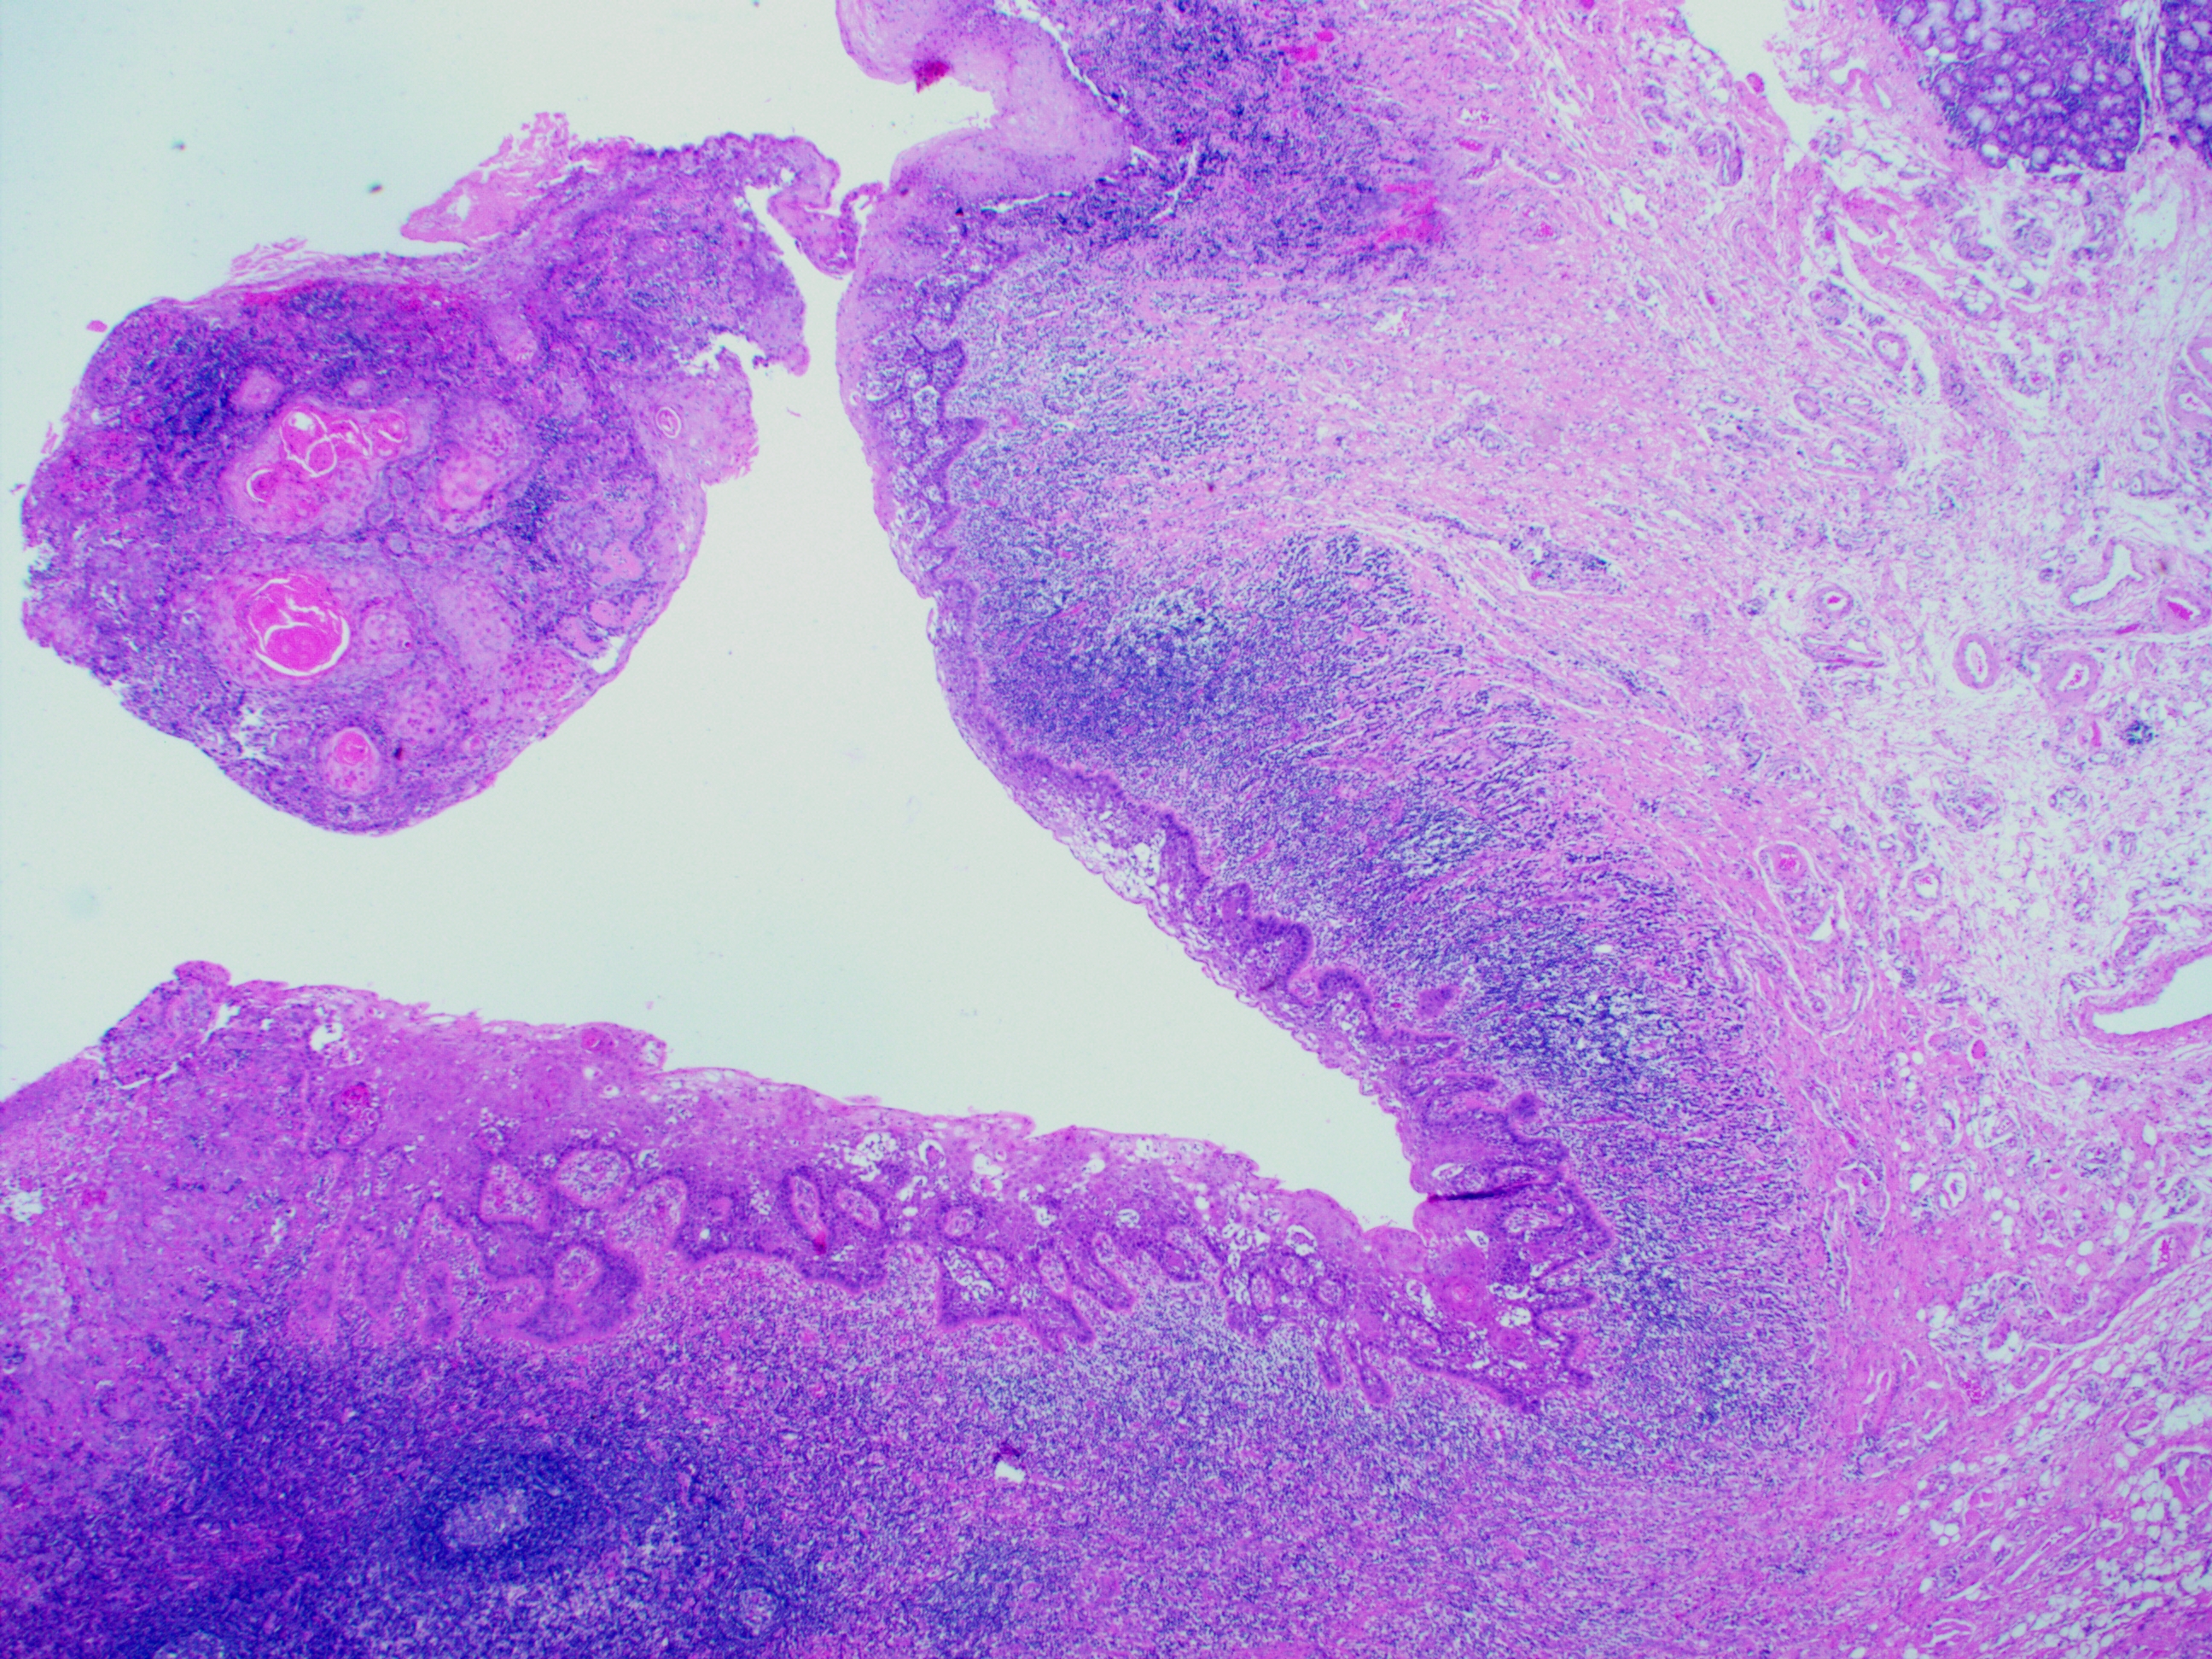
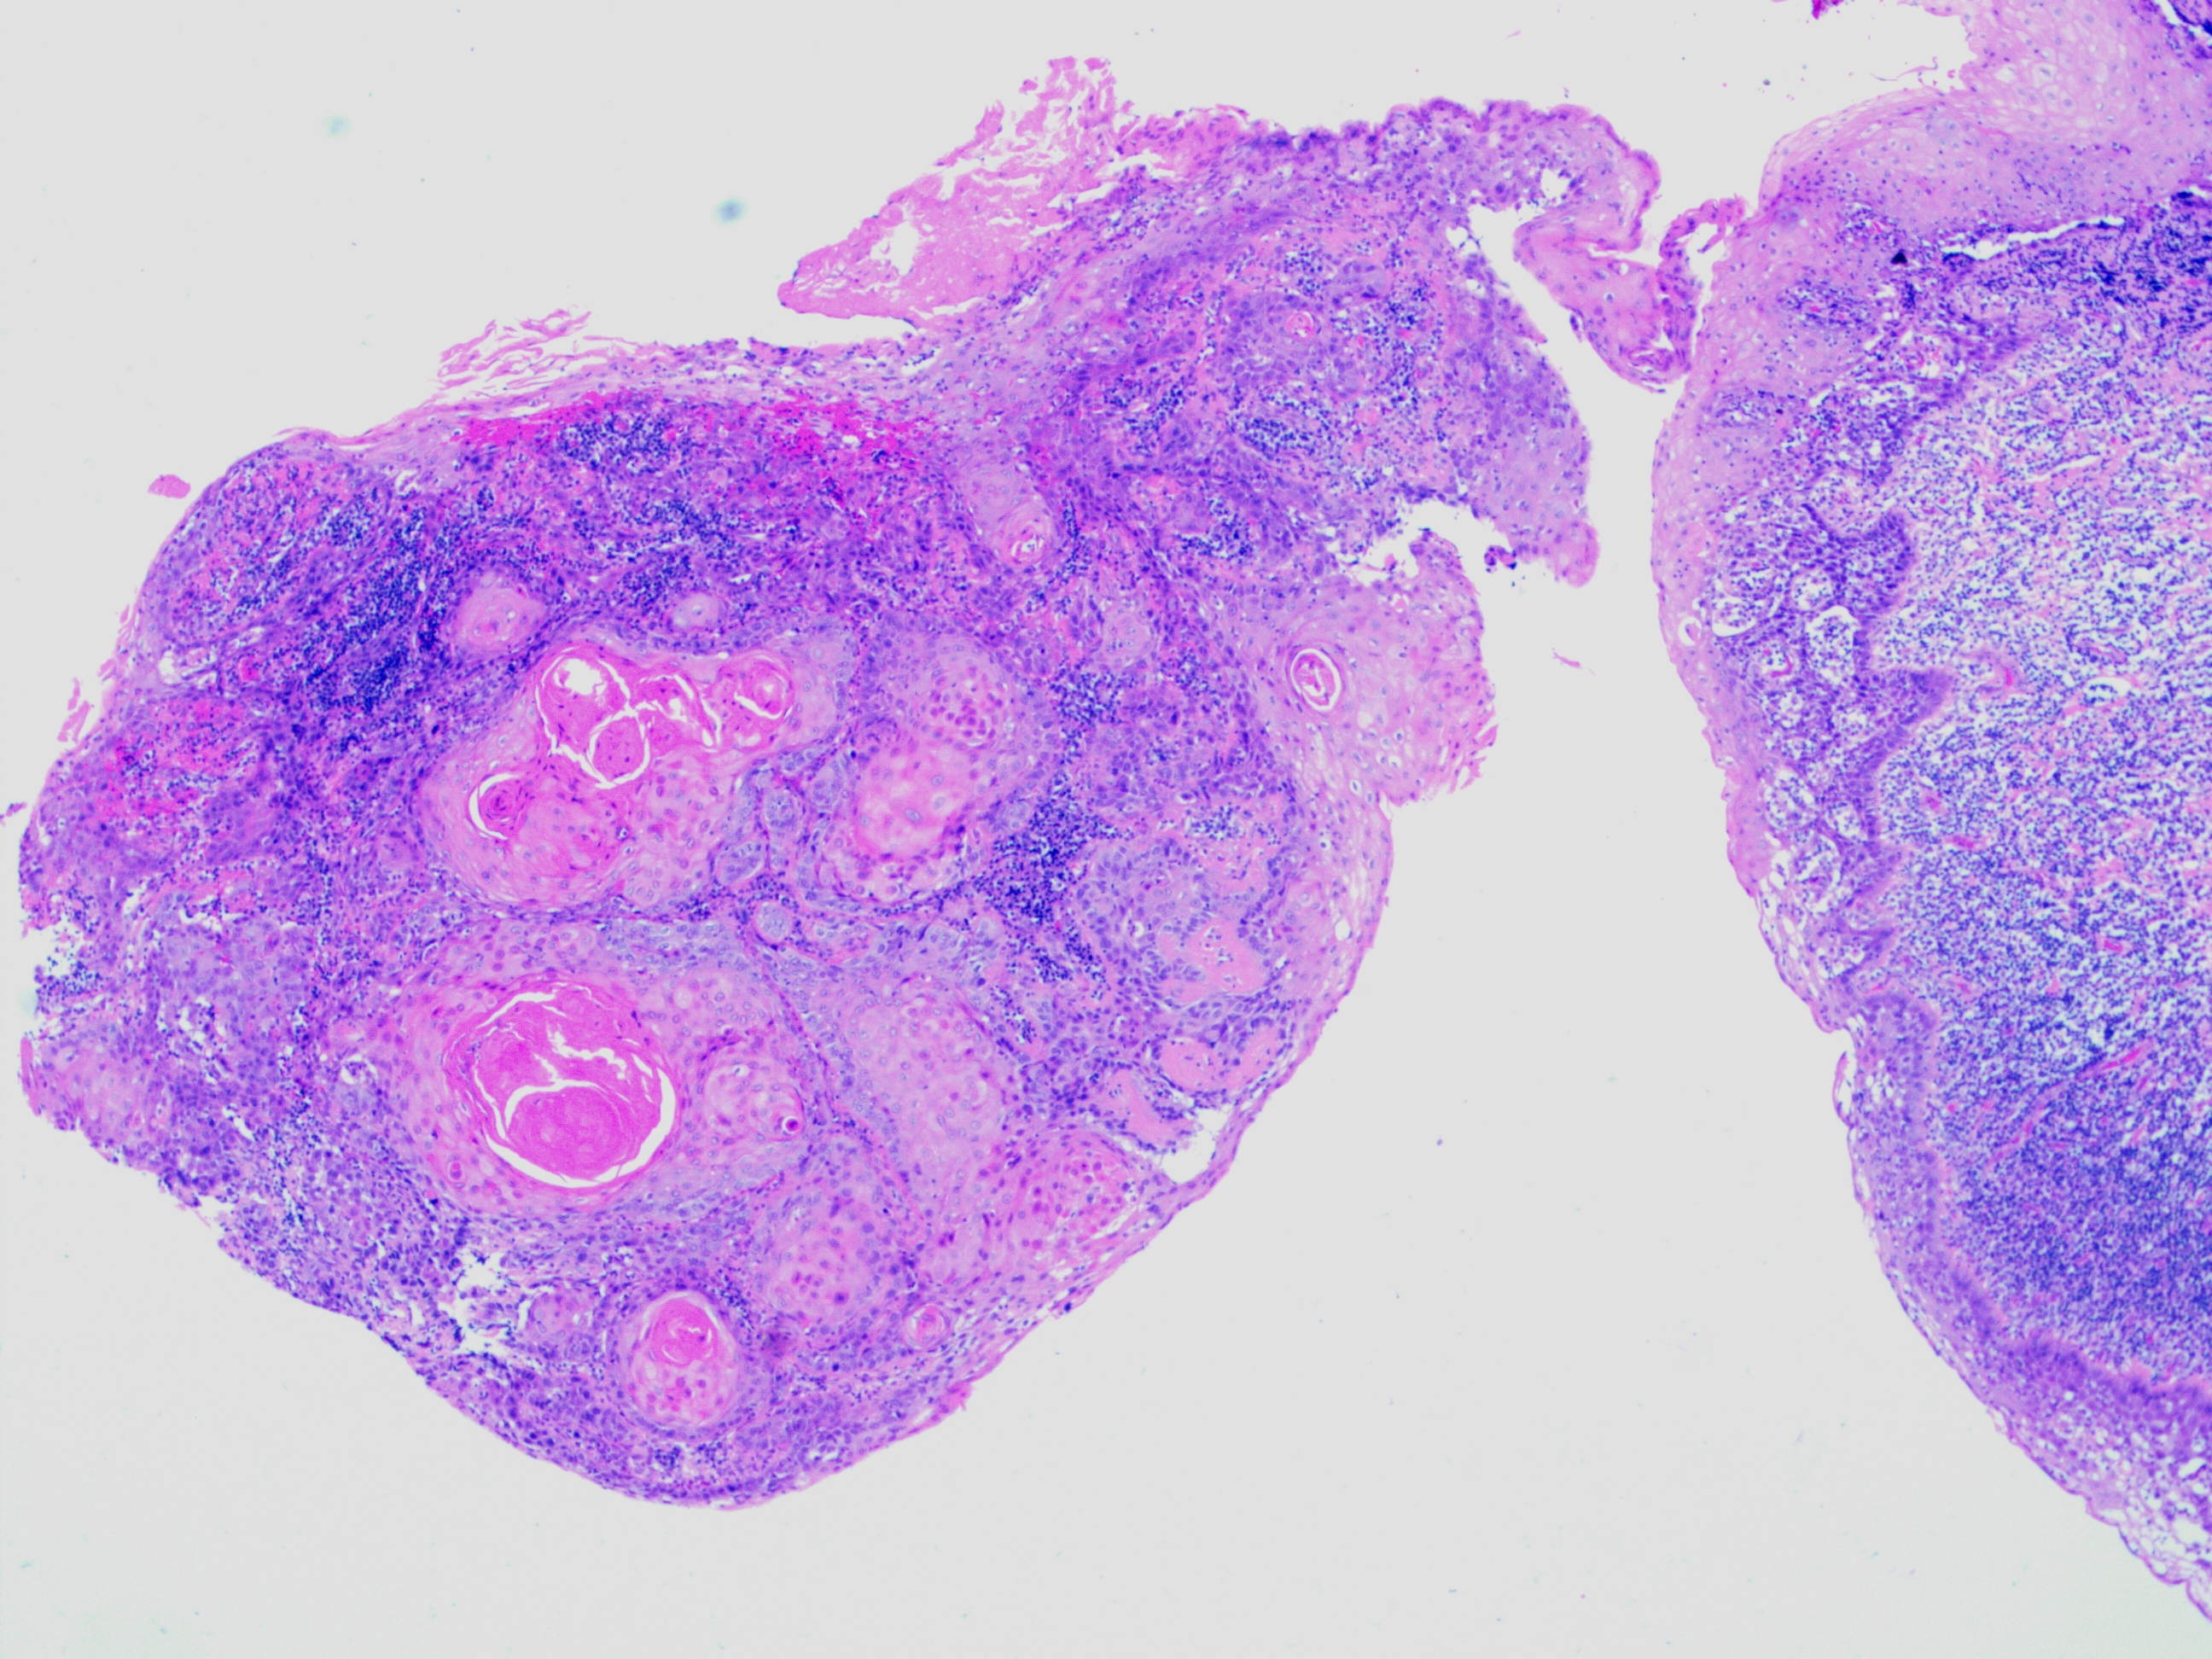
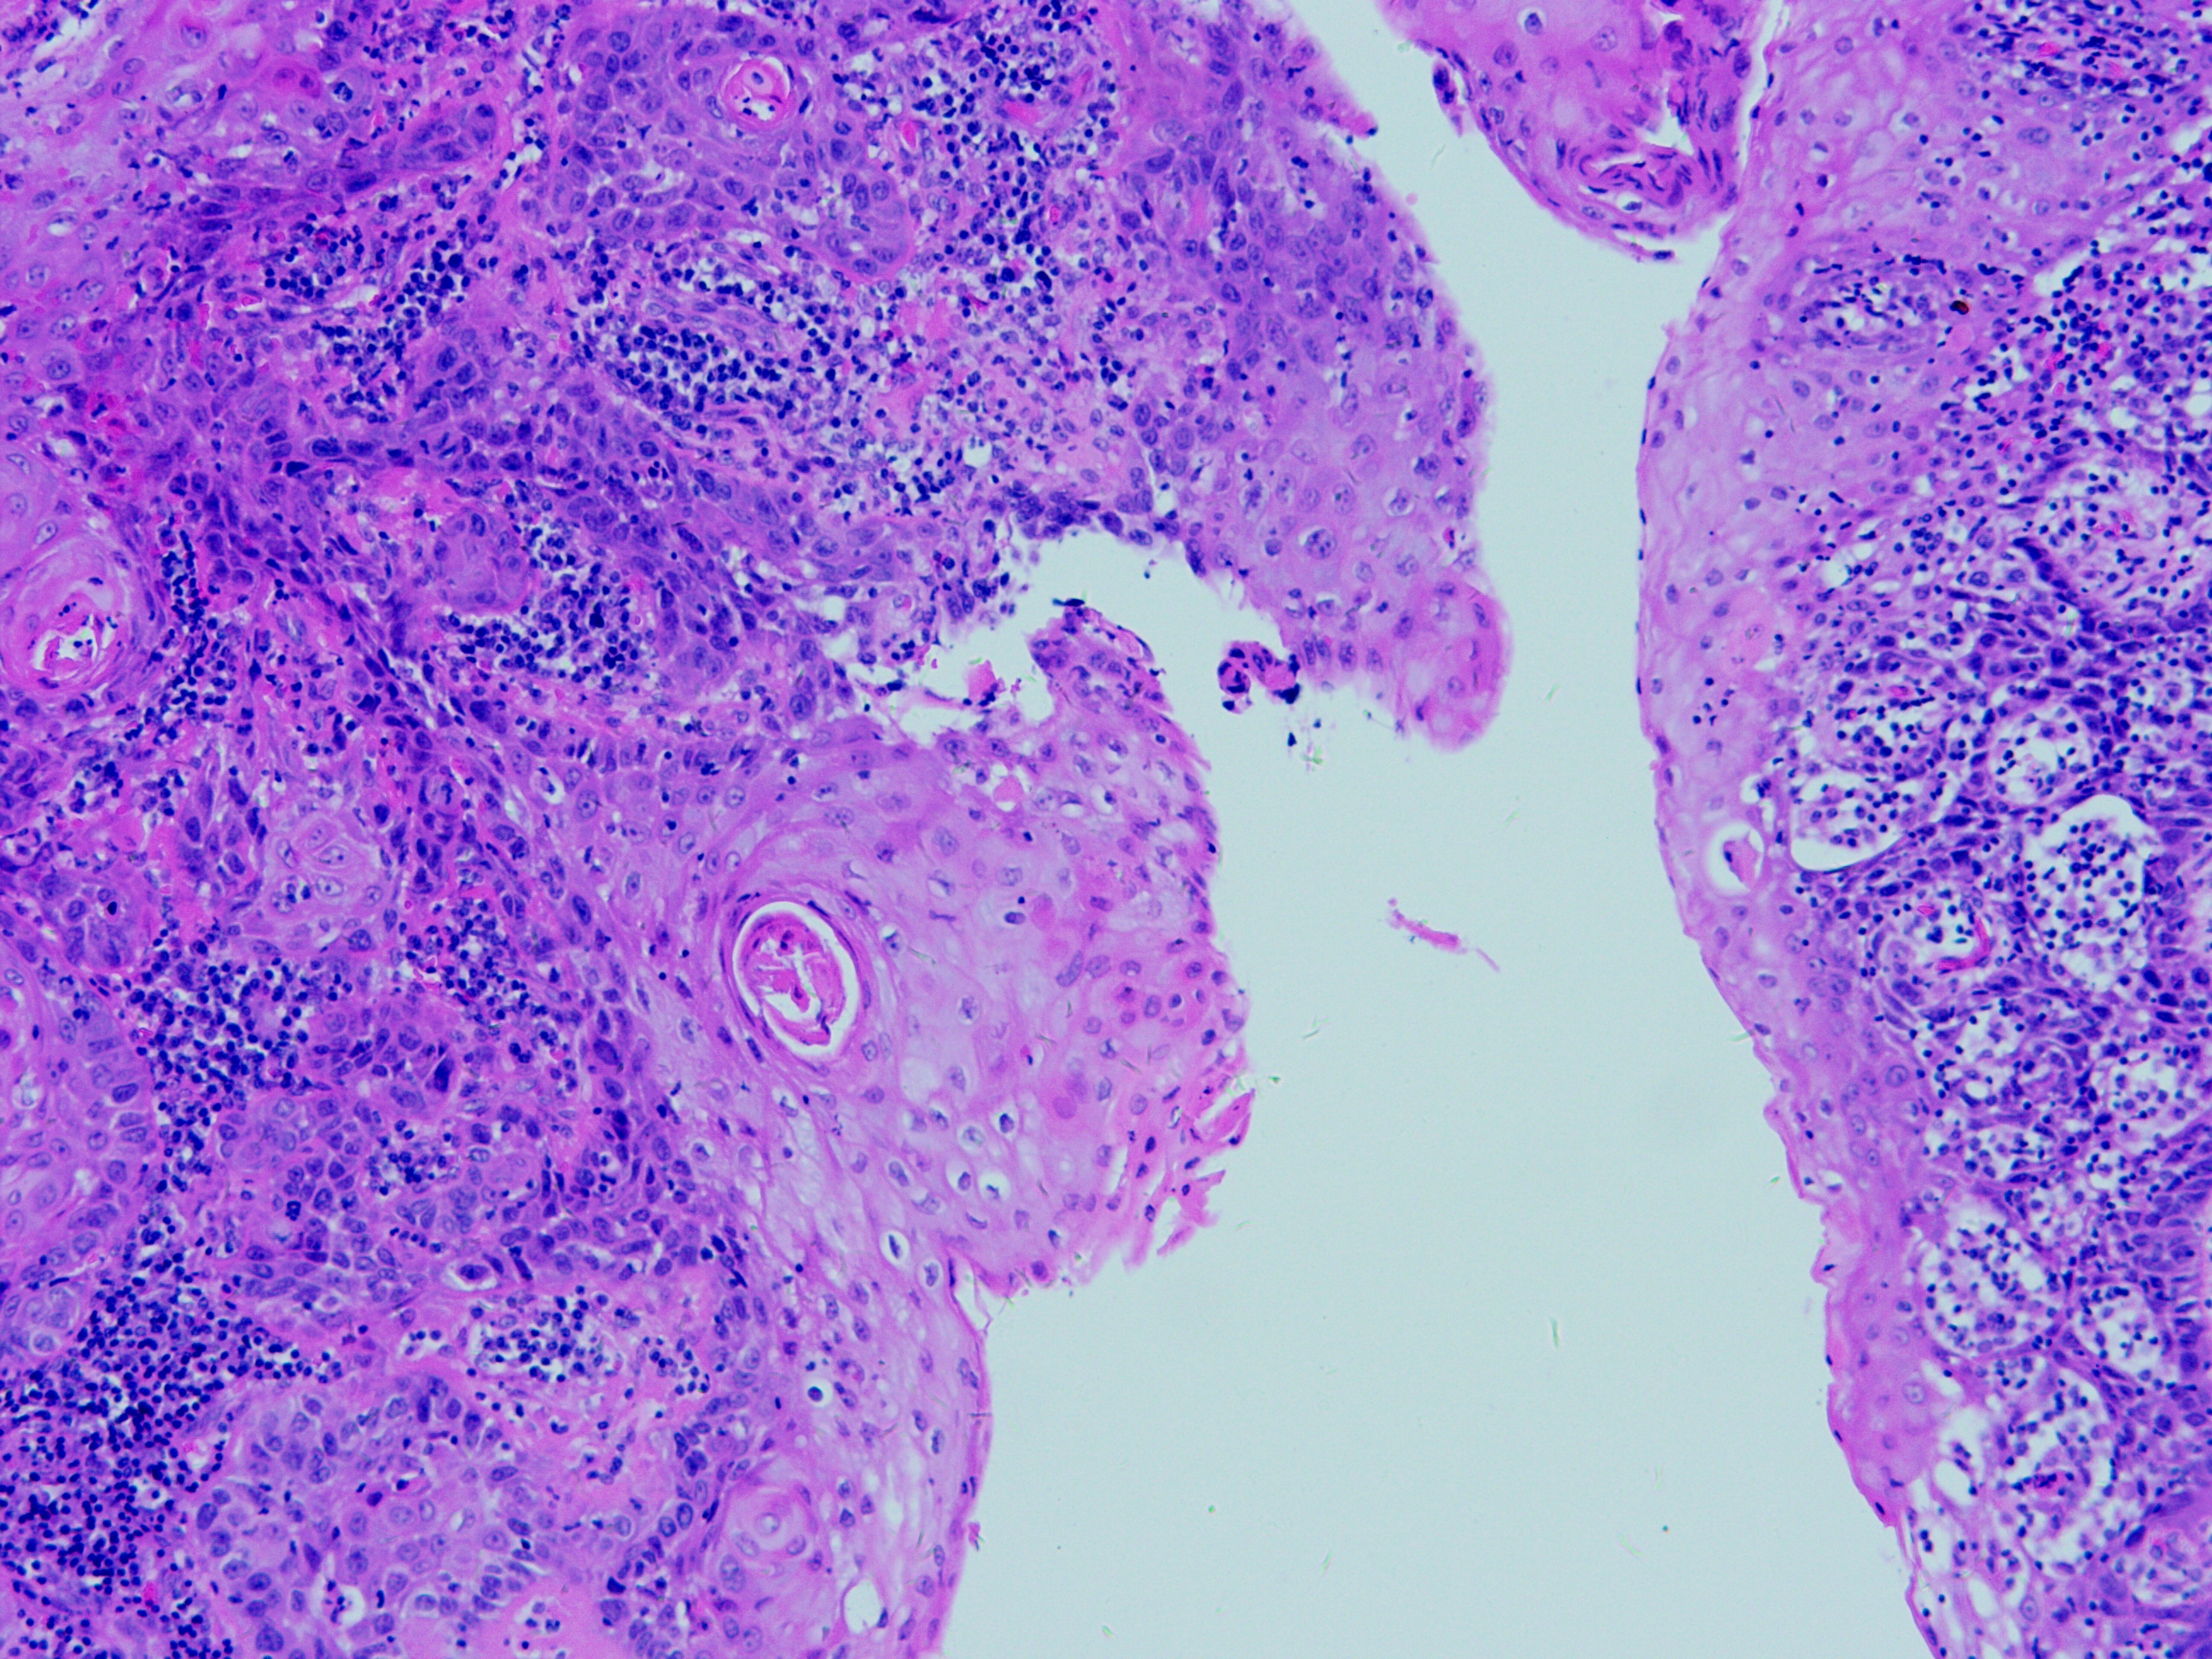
Paraffin section from the tongue, H&E: three views of one area from the tumor at original magnifications of x20, x40 and x100, in that order.
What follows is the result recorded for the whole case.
The diagnosis is moderately differentiated squamous cell carcinoma (G2).